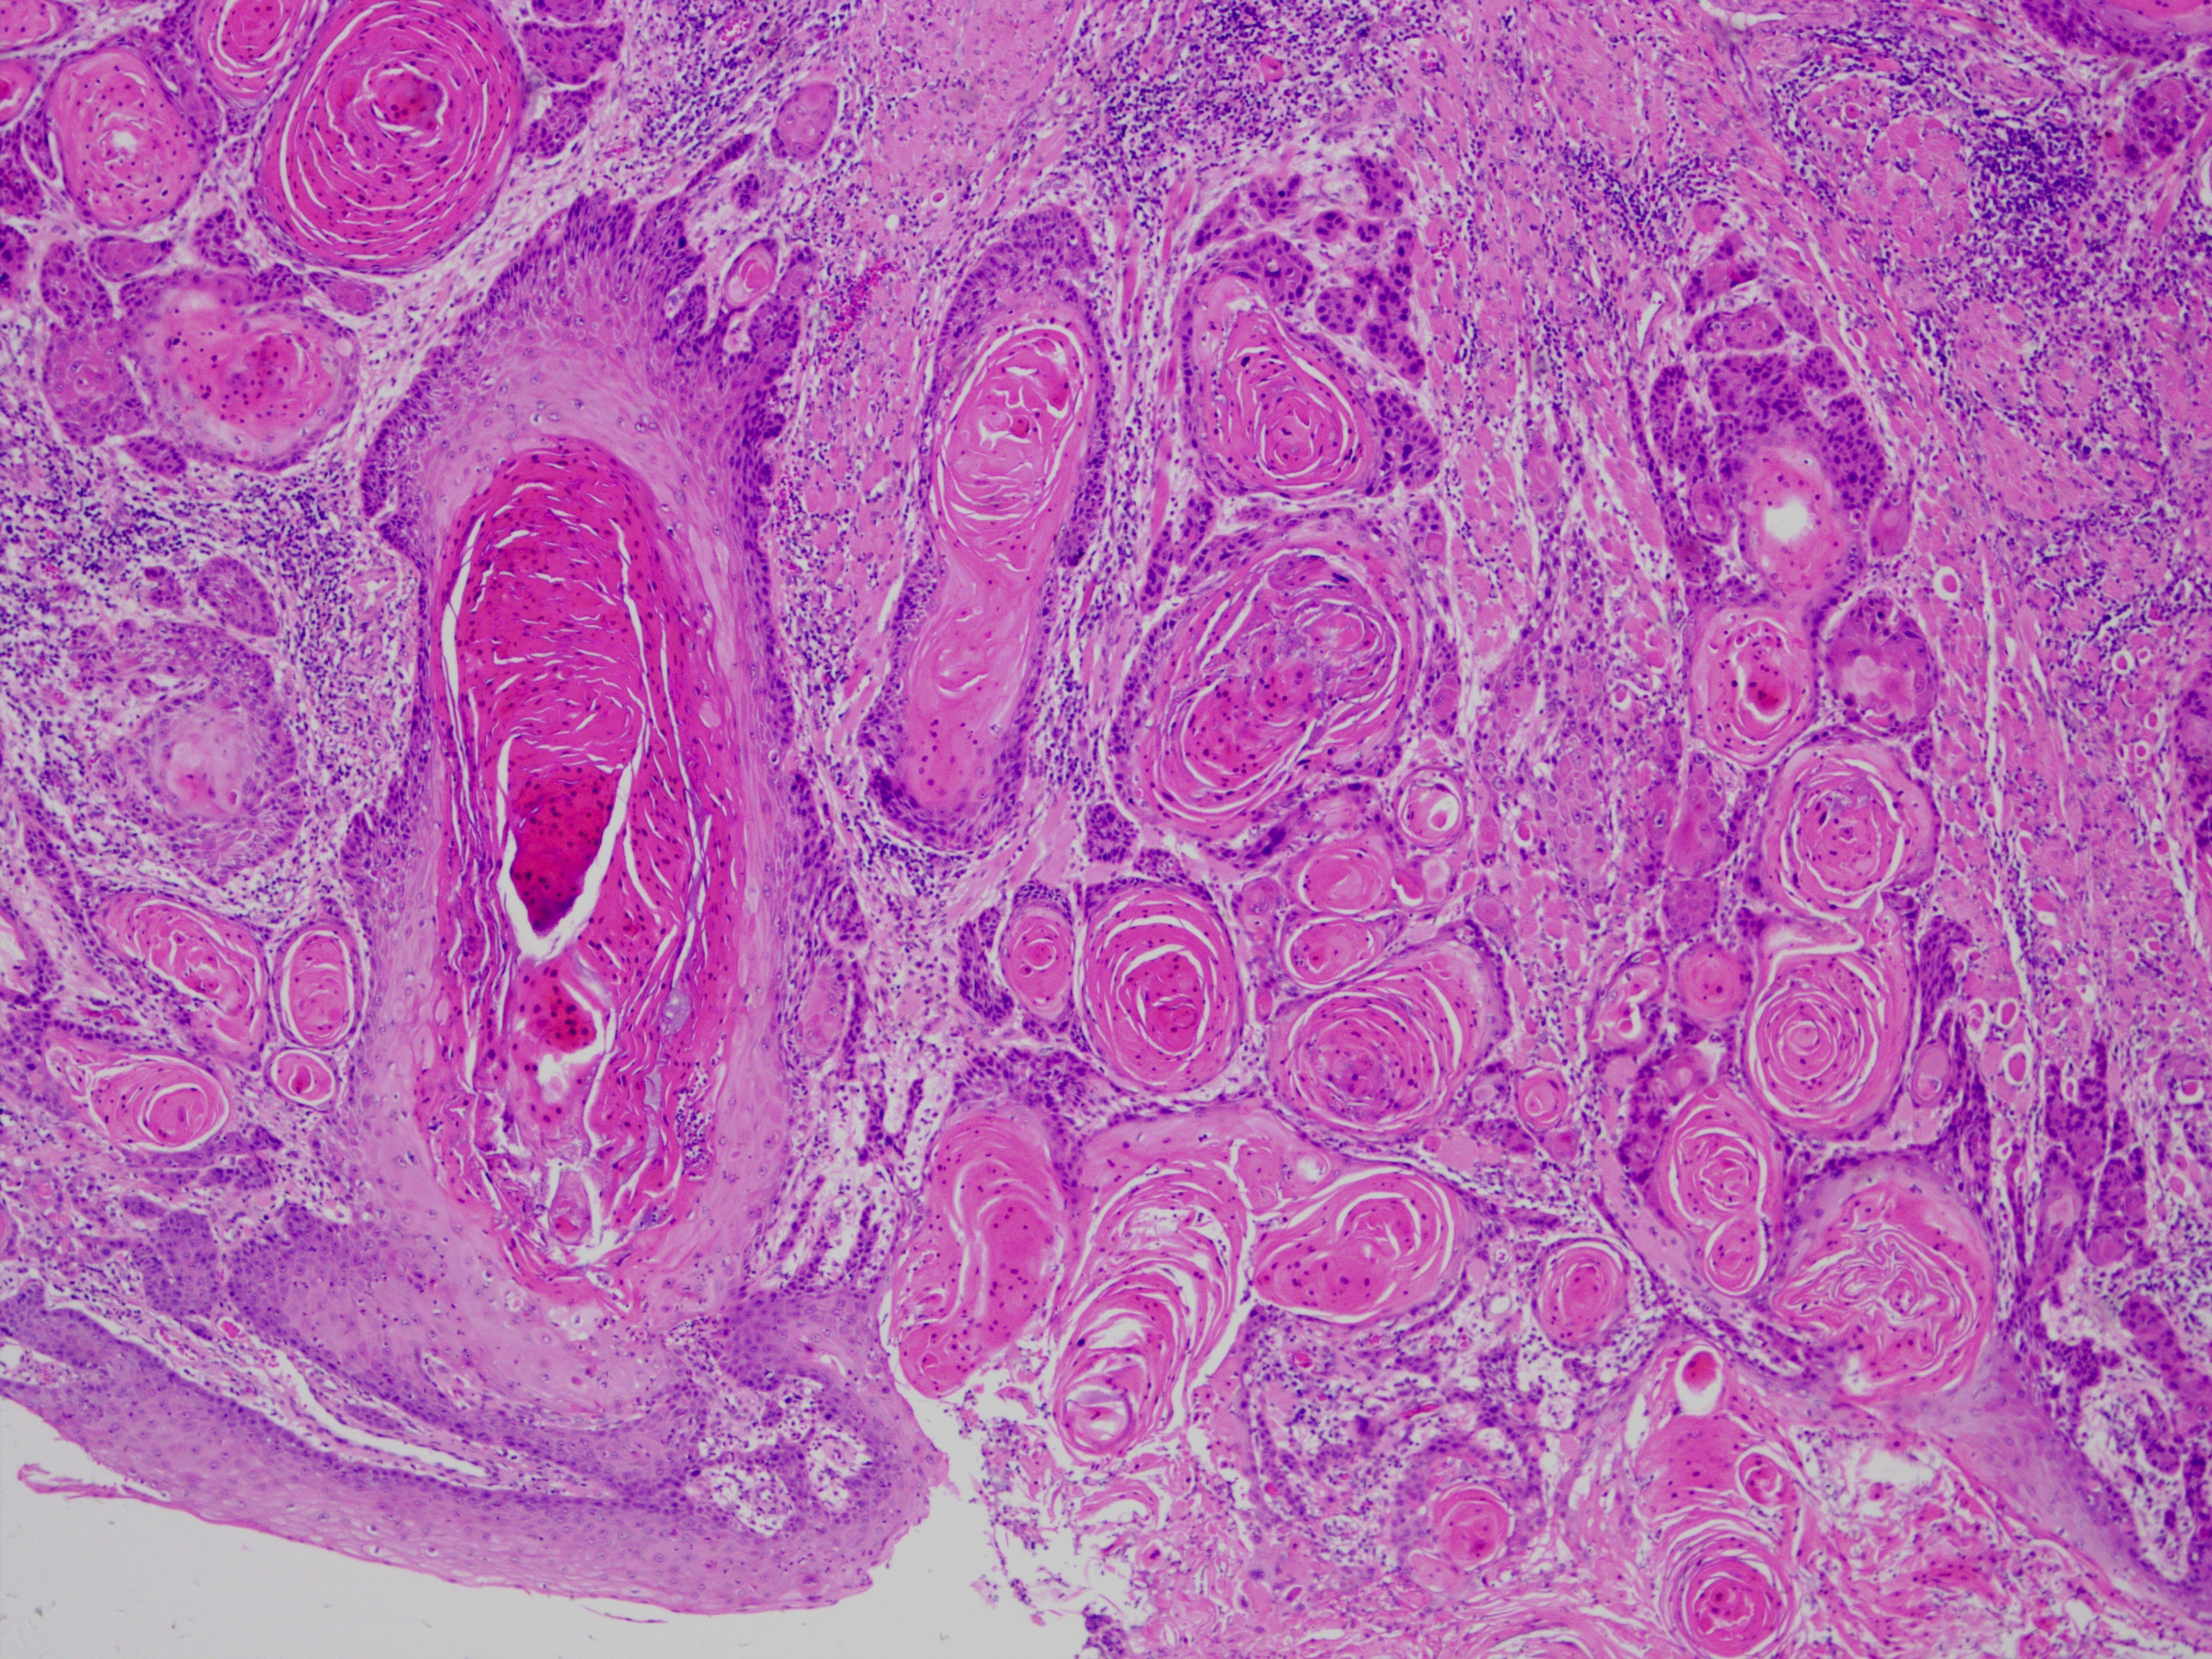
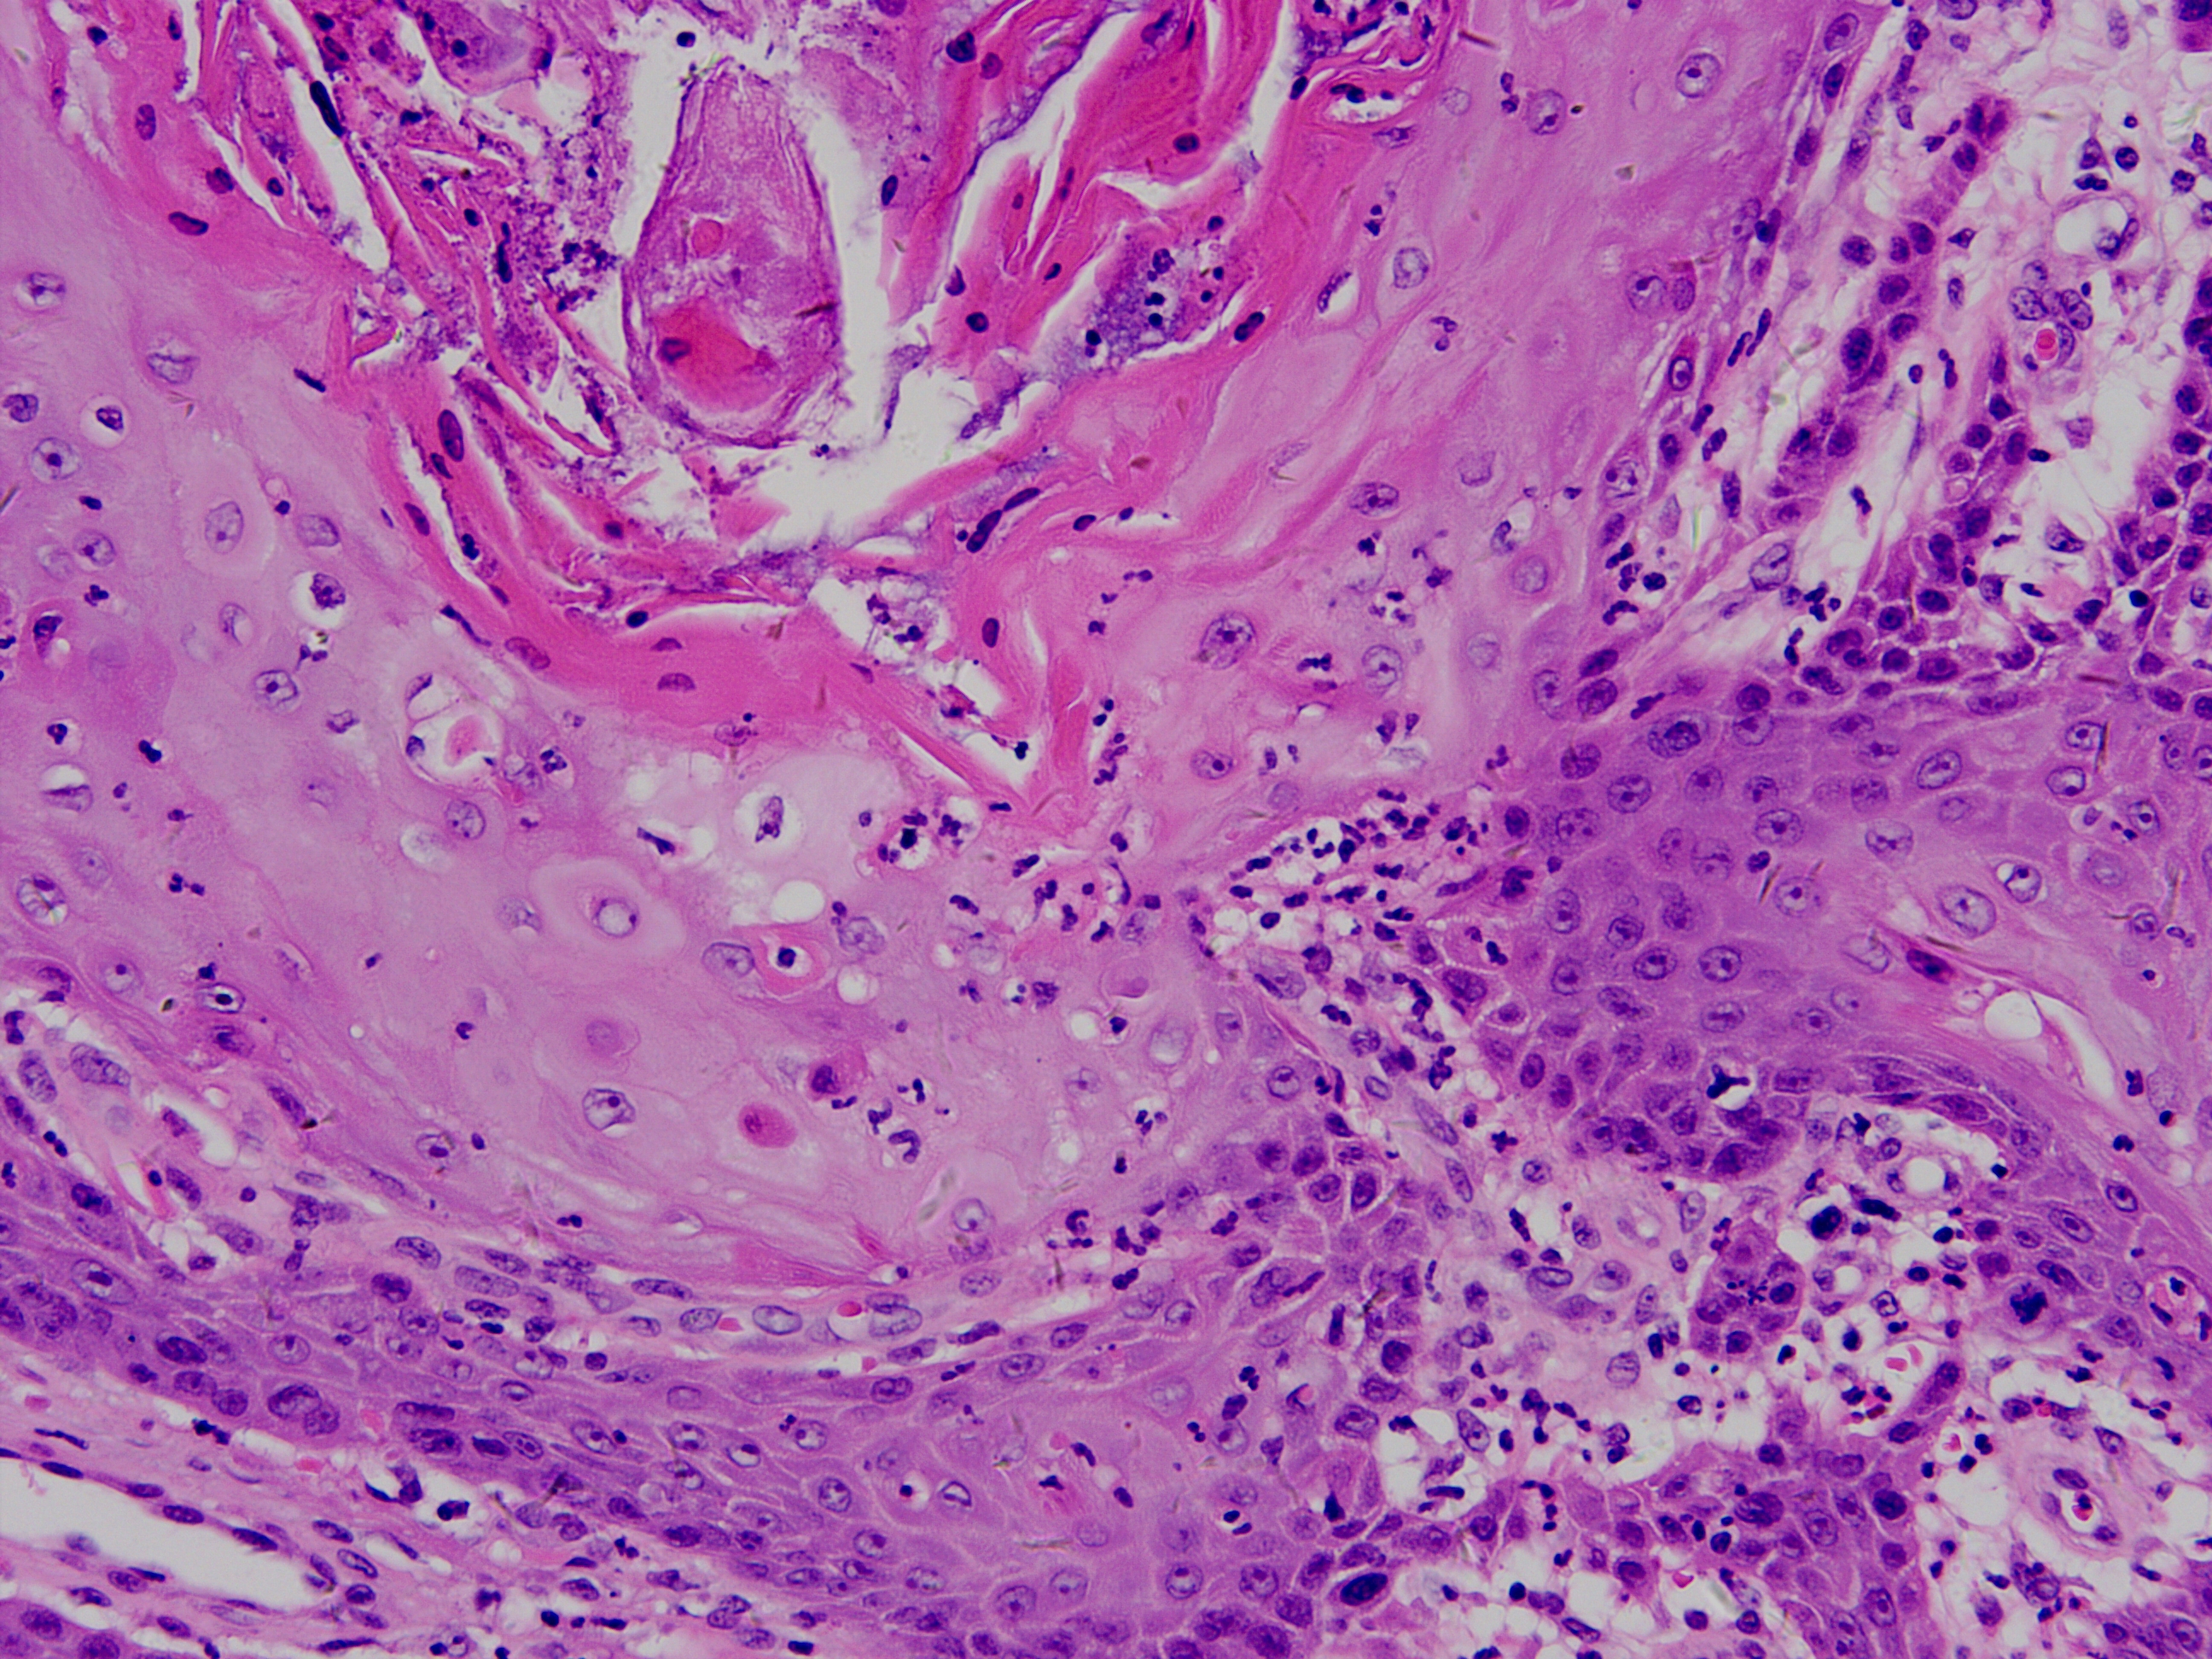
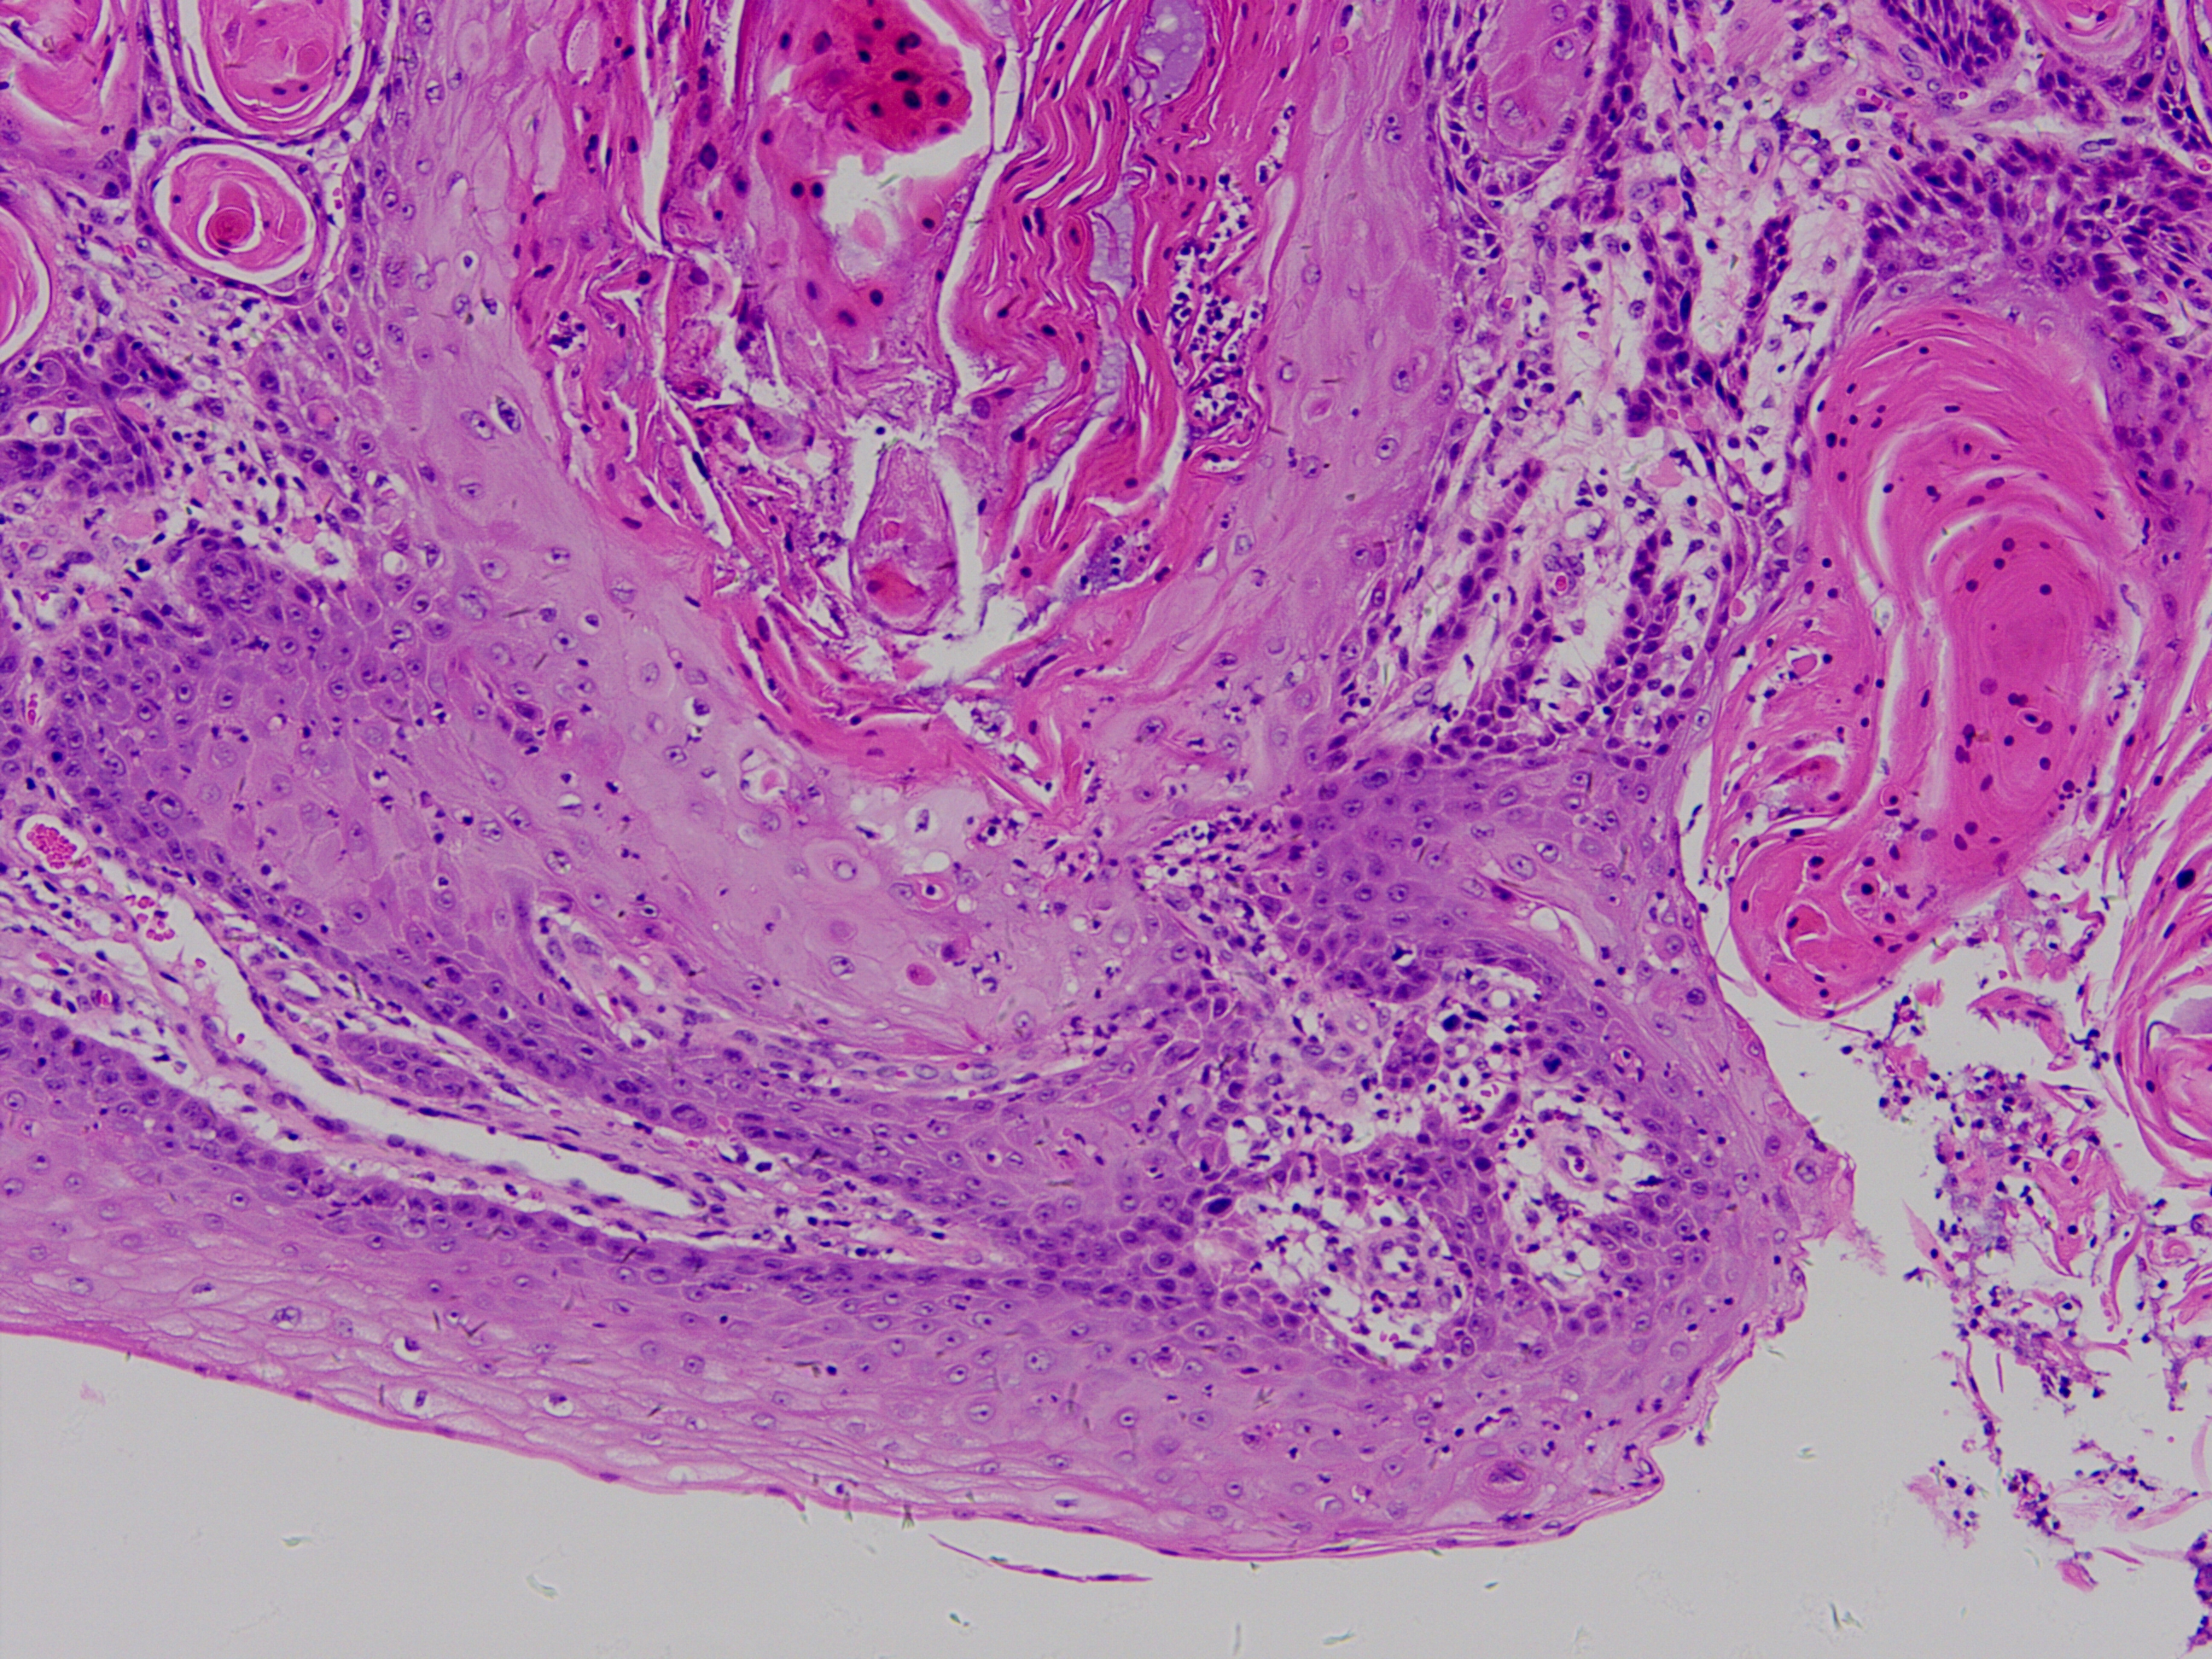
Paraffin section from the tongue, H&E: three microscope photos from the lesion with objectives of 4×, 20× and 10×, in that order.
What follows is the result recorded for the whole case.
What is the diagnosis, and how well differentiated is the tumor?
Squamous cell carcinoma, moderately differentiated.